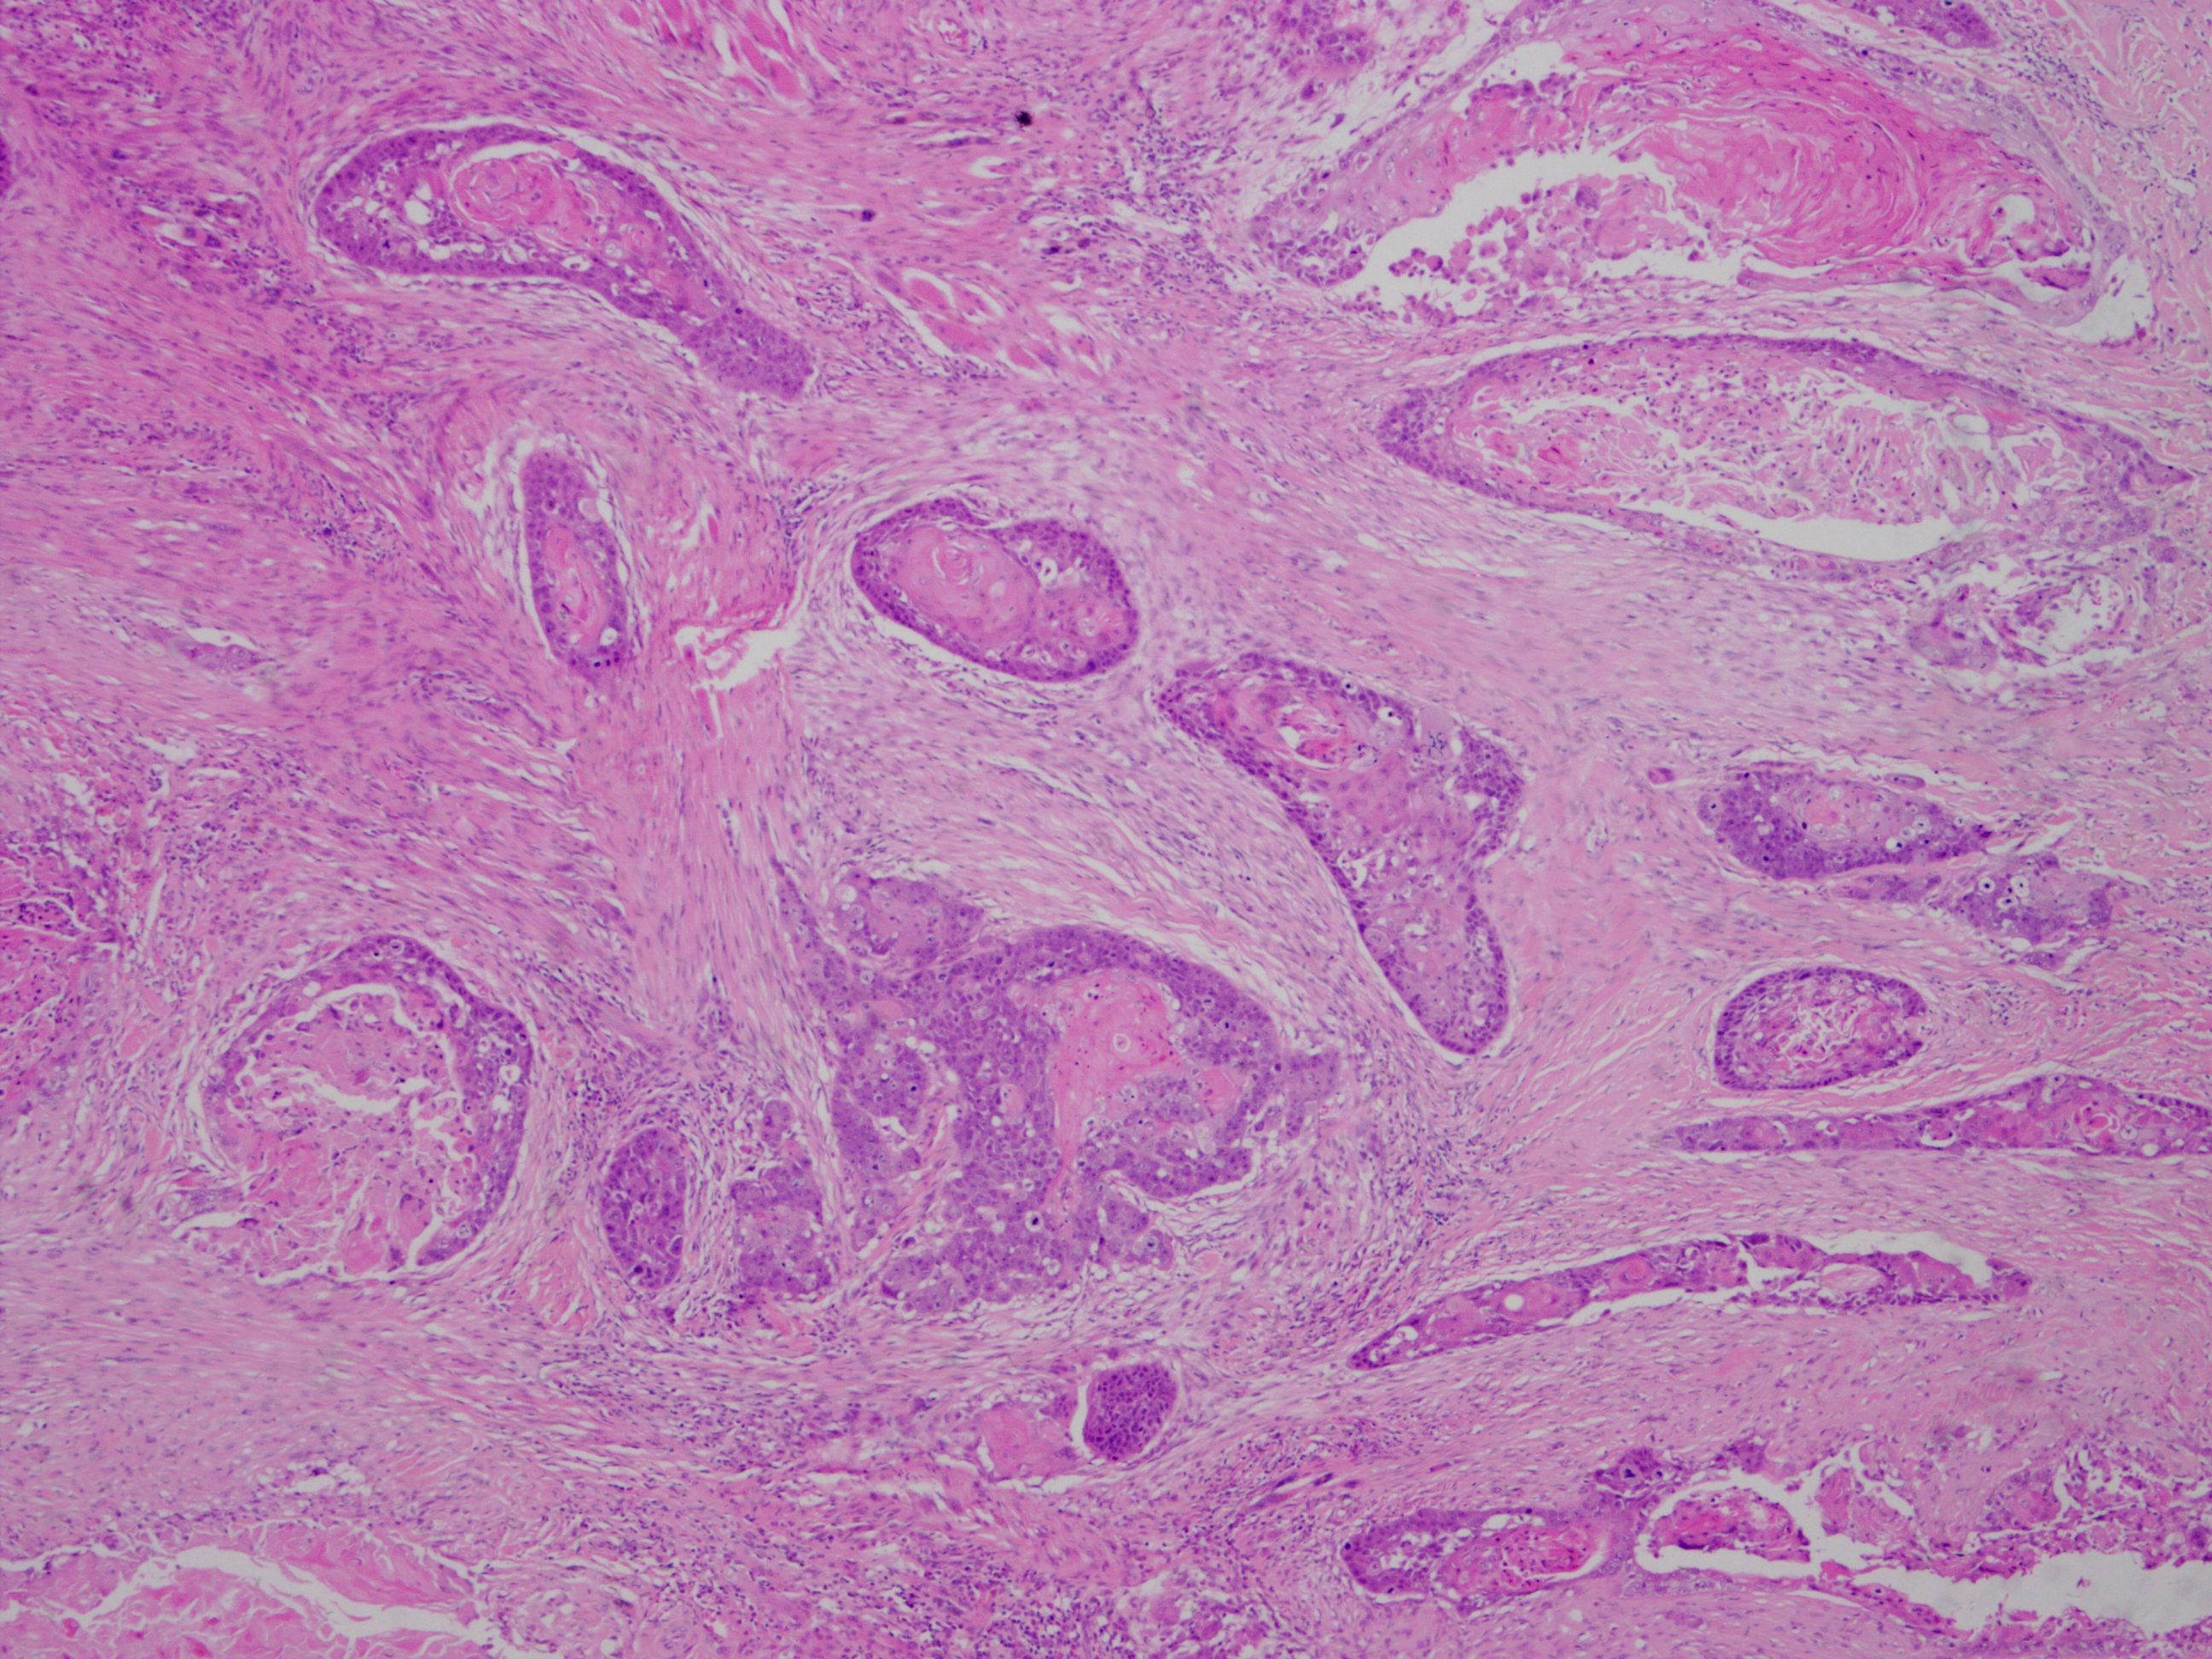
(H&E, ×40)
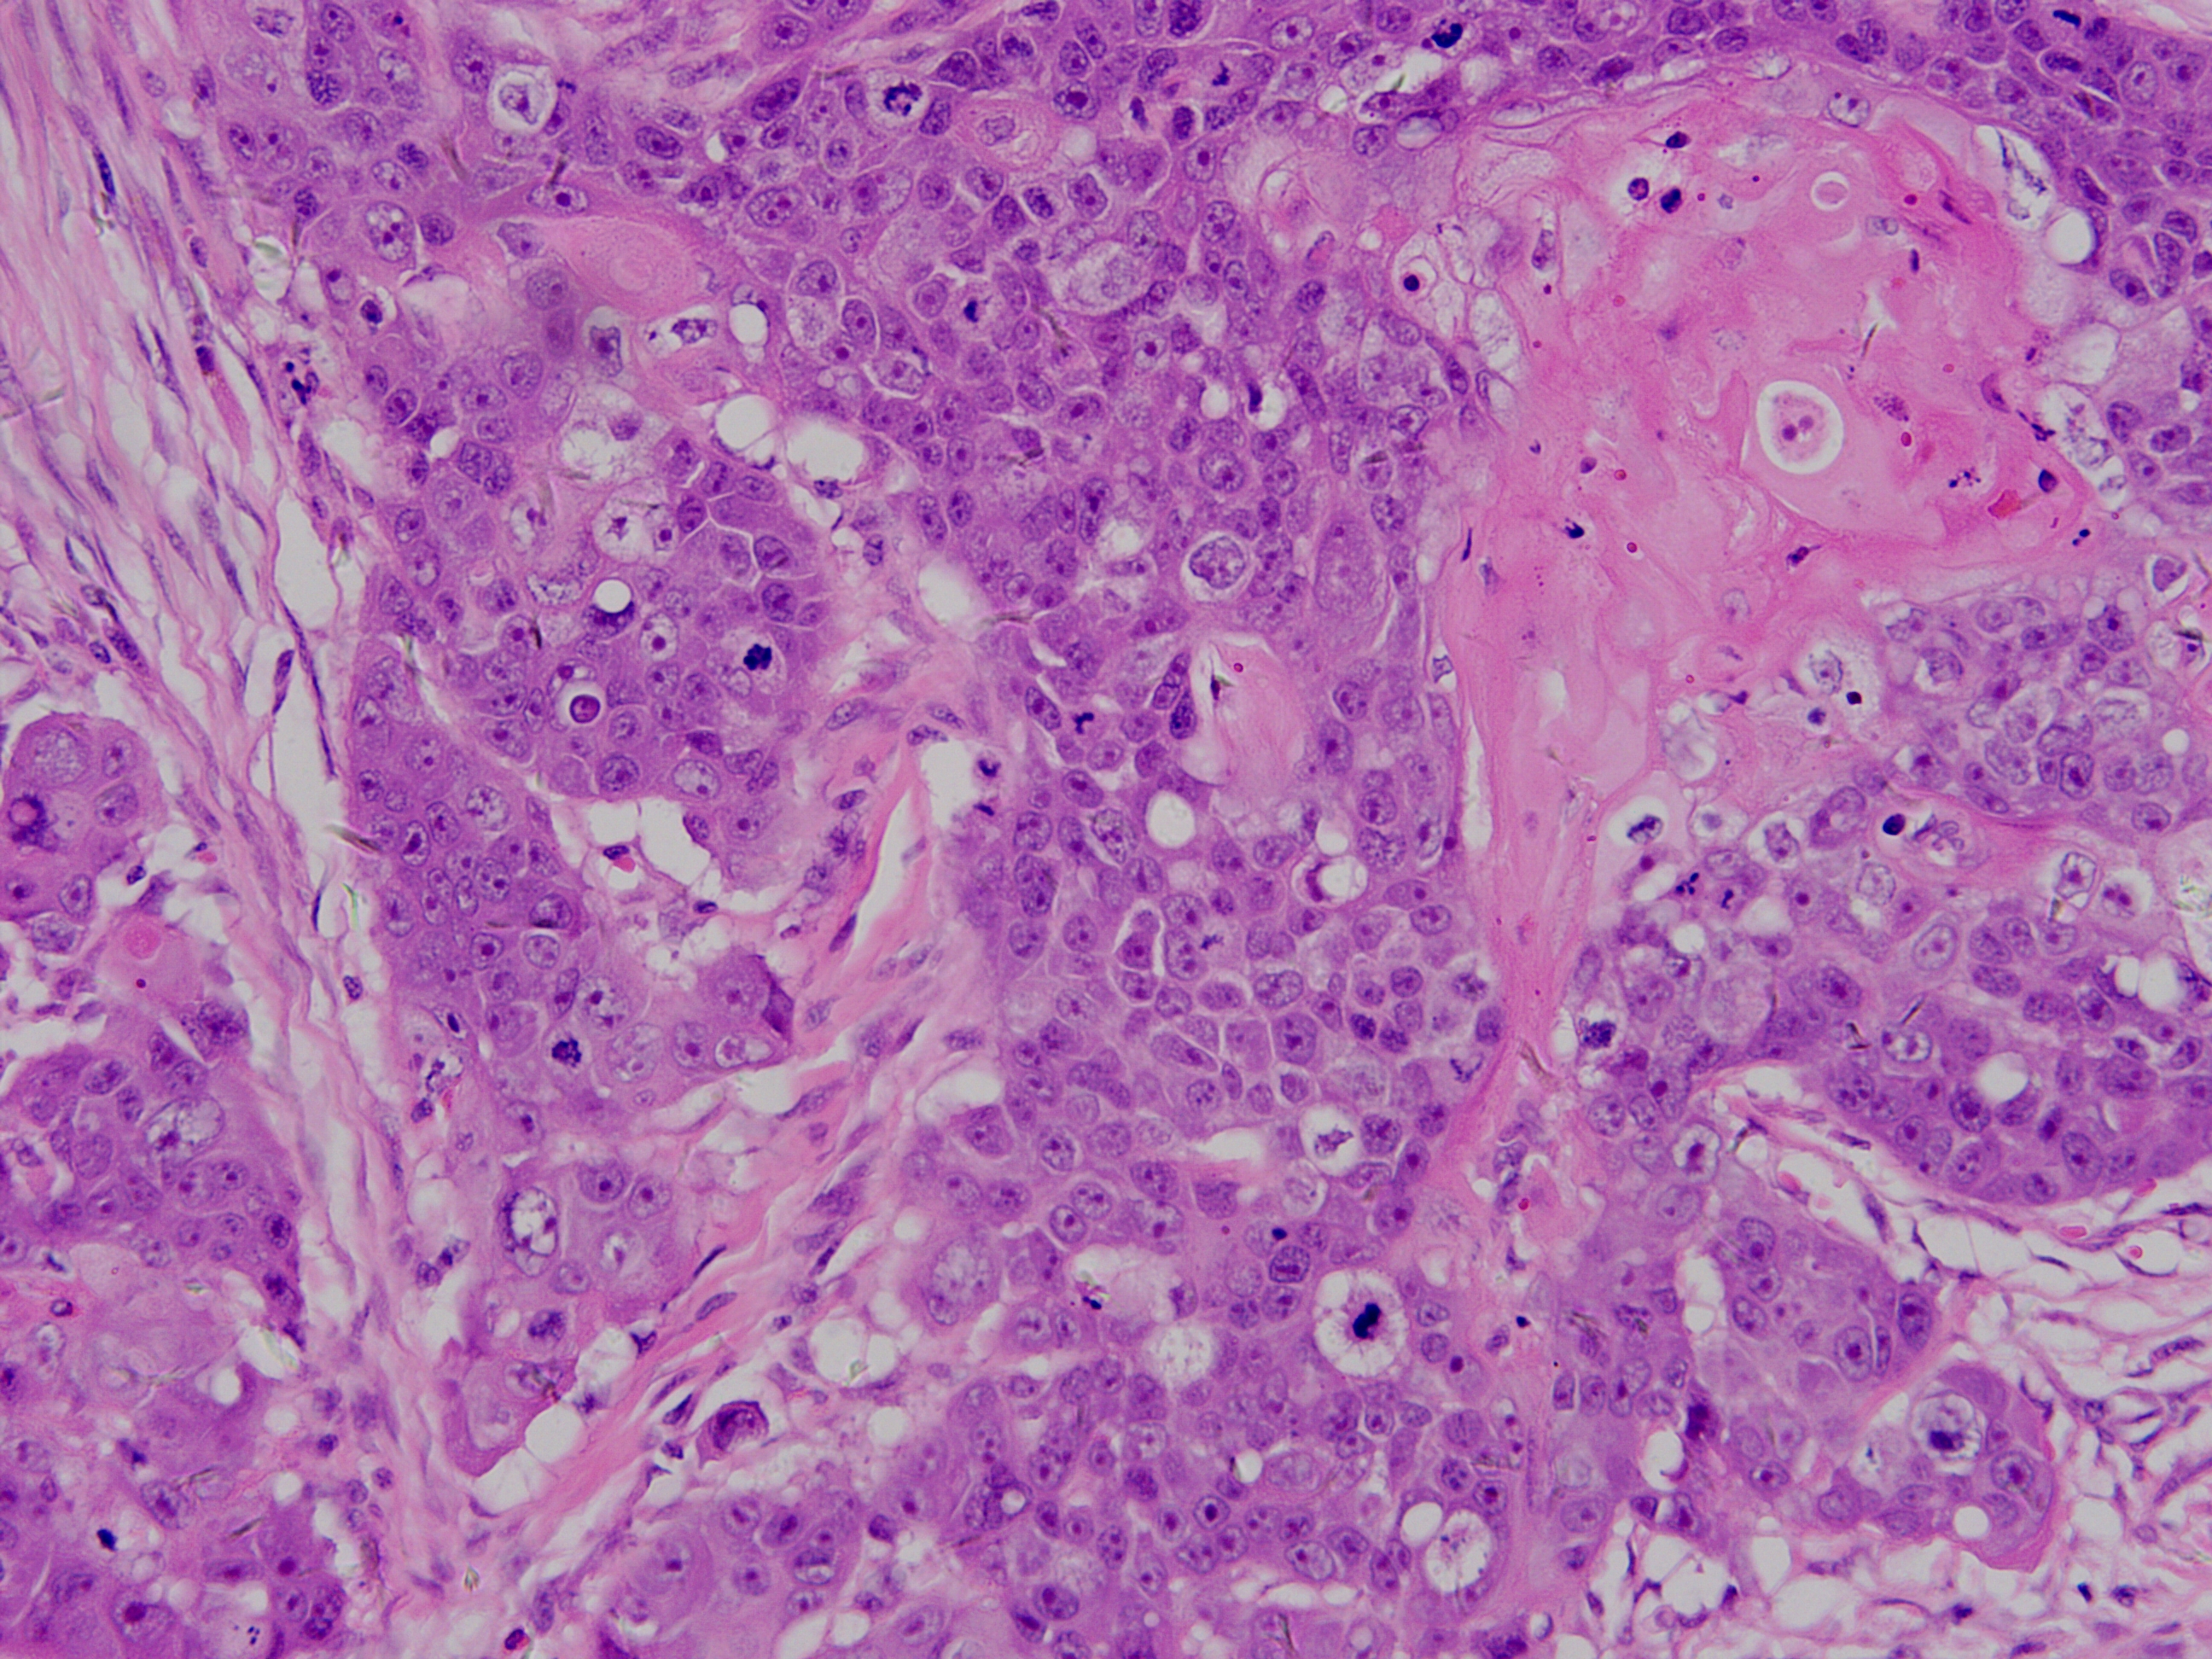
(H&E, ×200)
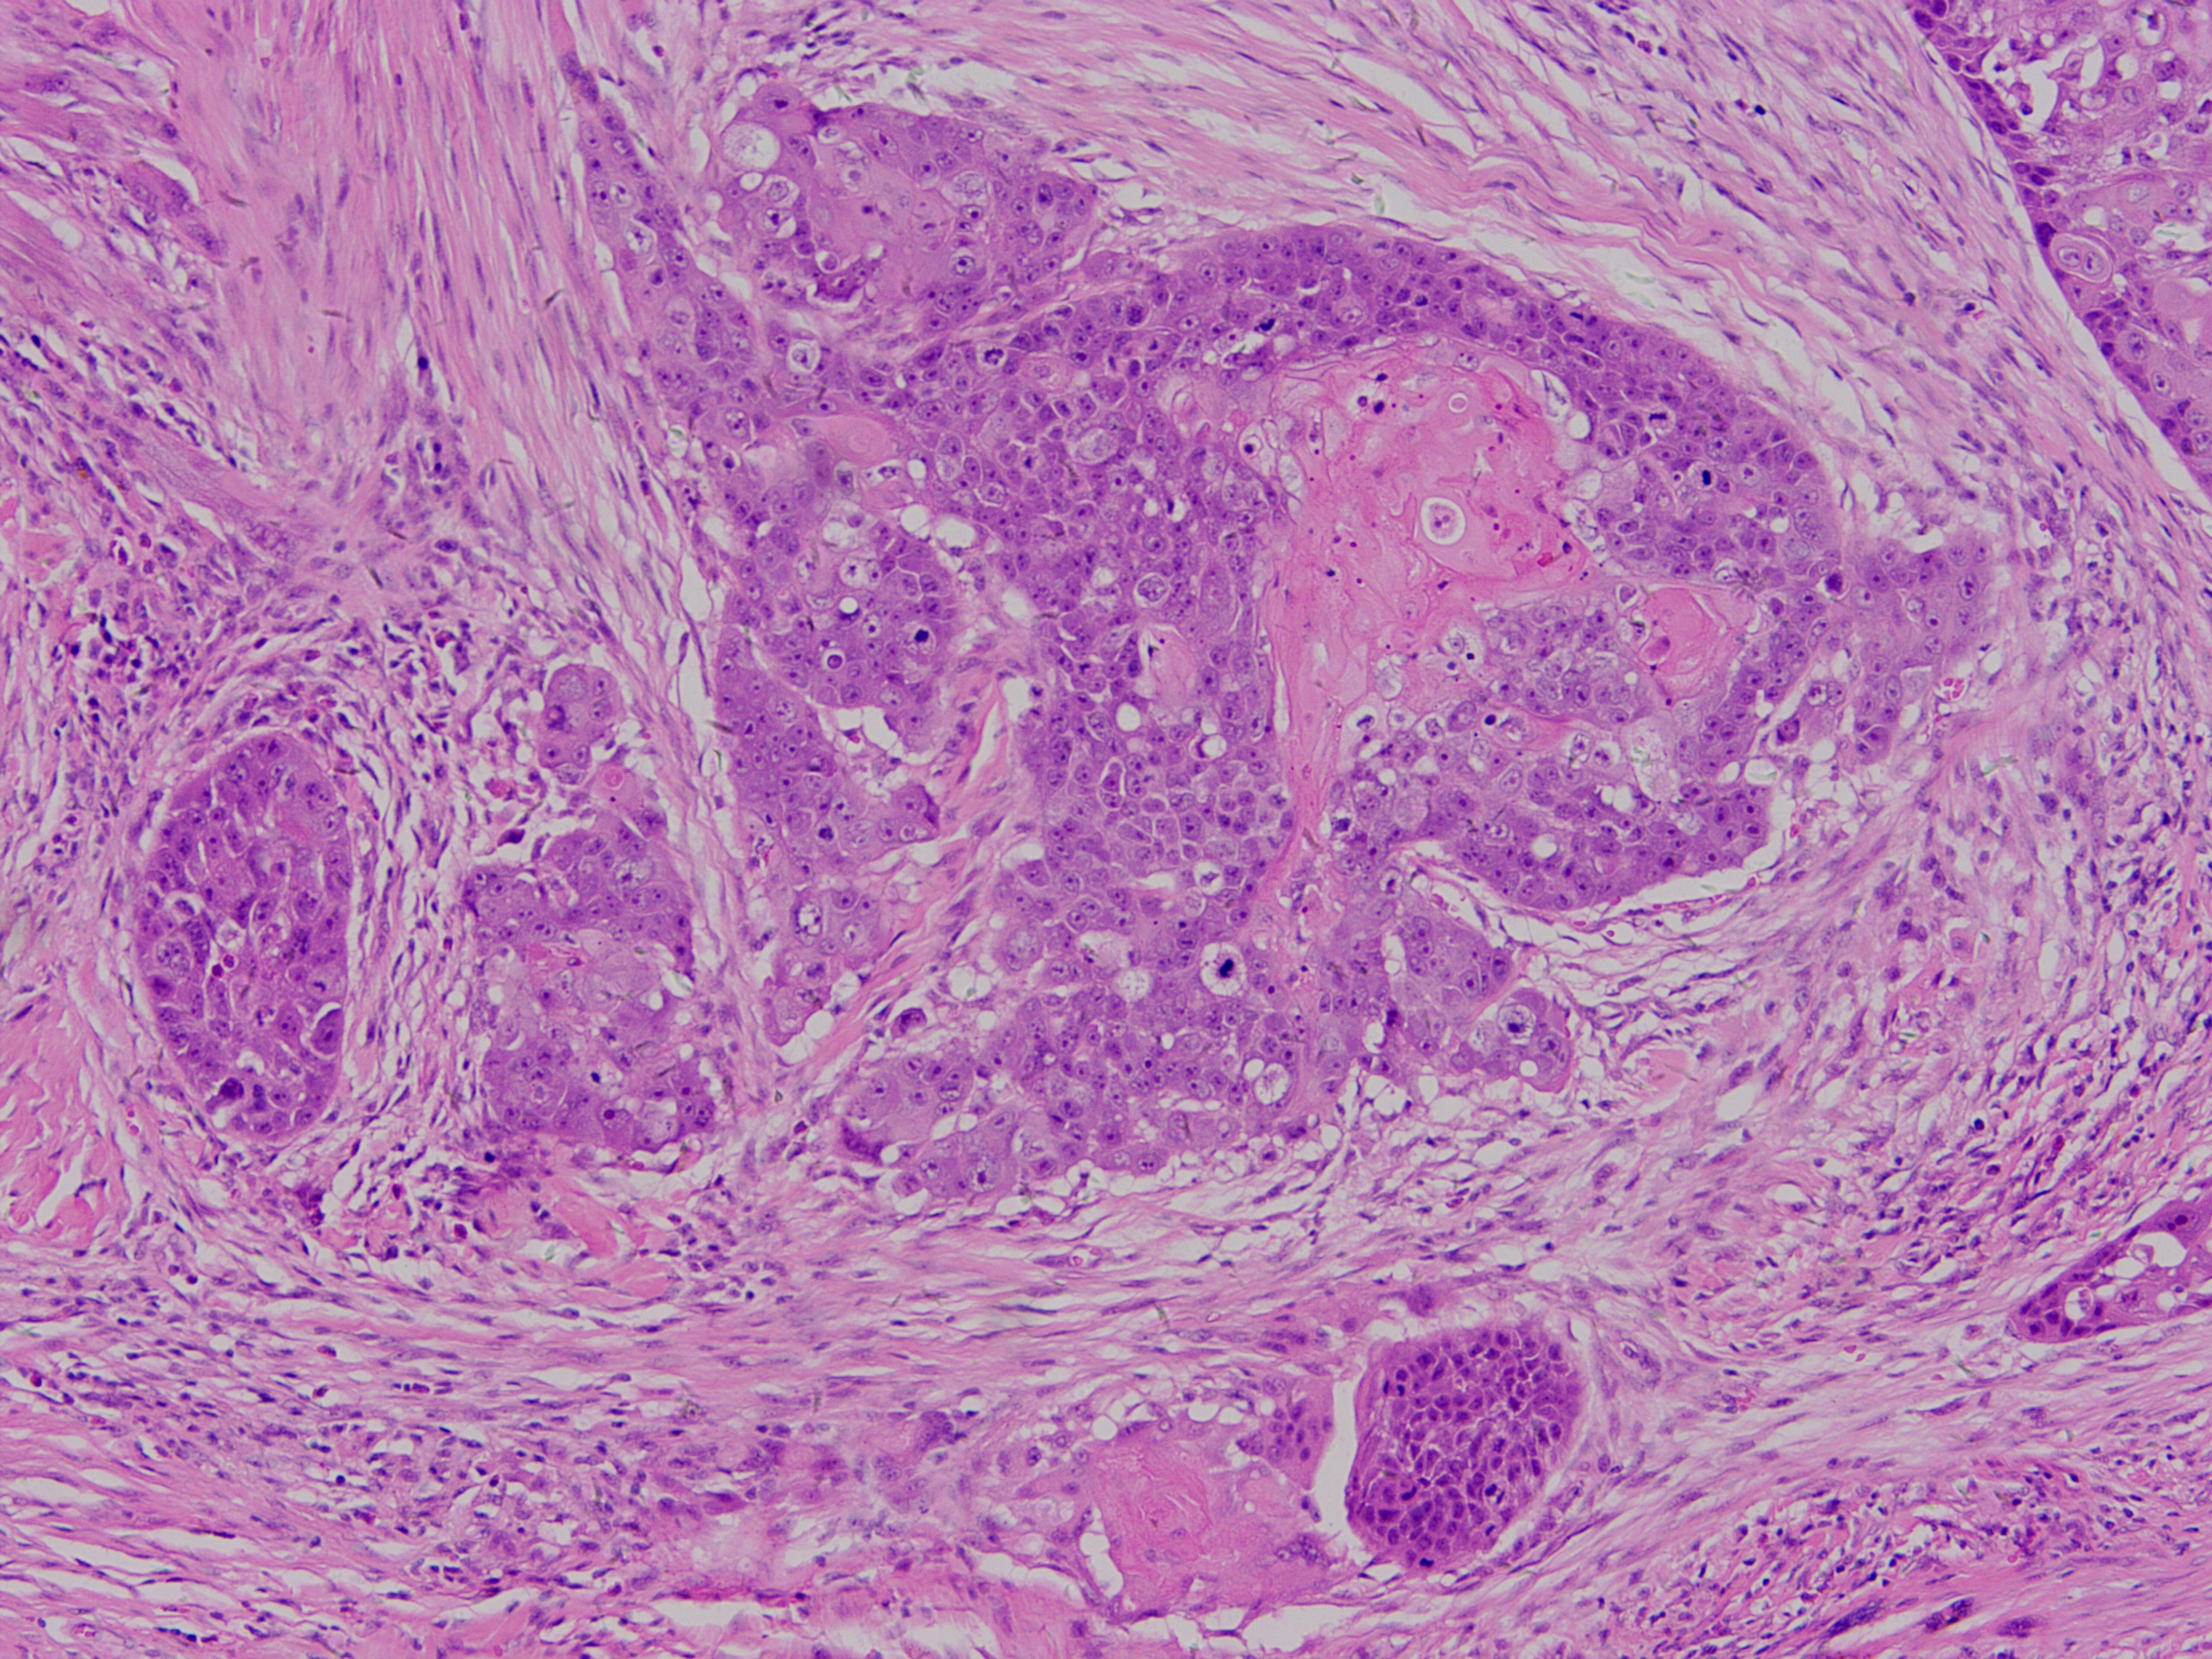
(H&E, ×100)
Hematoxylin and eosin section from the tongue, with the center of the lesion photographed through the microscope.
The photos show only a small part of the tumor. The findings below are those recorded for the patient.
Pathology gave a diagnosis of well differentiated squamous cell carcinoma of the tongue. The record notes vascular invasion and metastasis to head and neck lymph nodes. The record does not list perineural invasion. The surgical margin was negative.